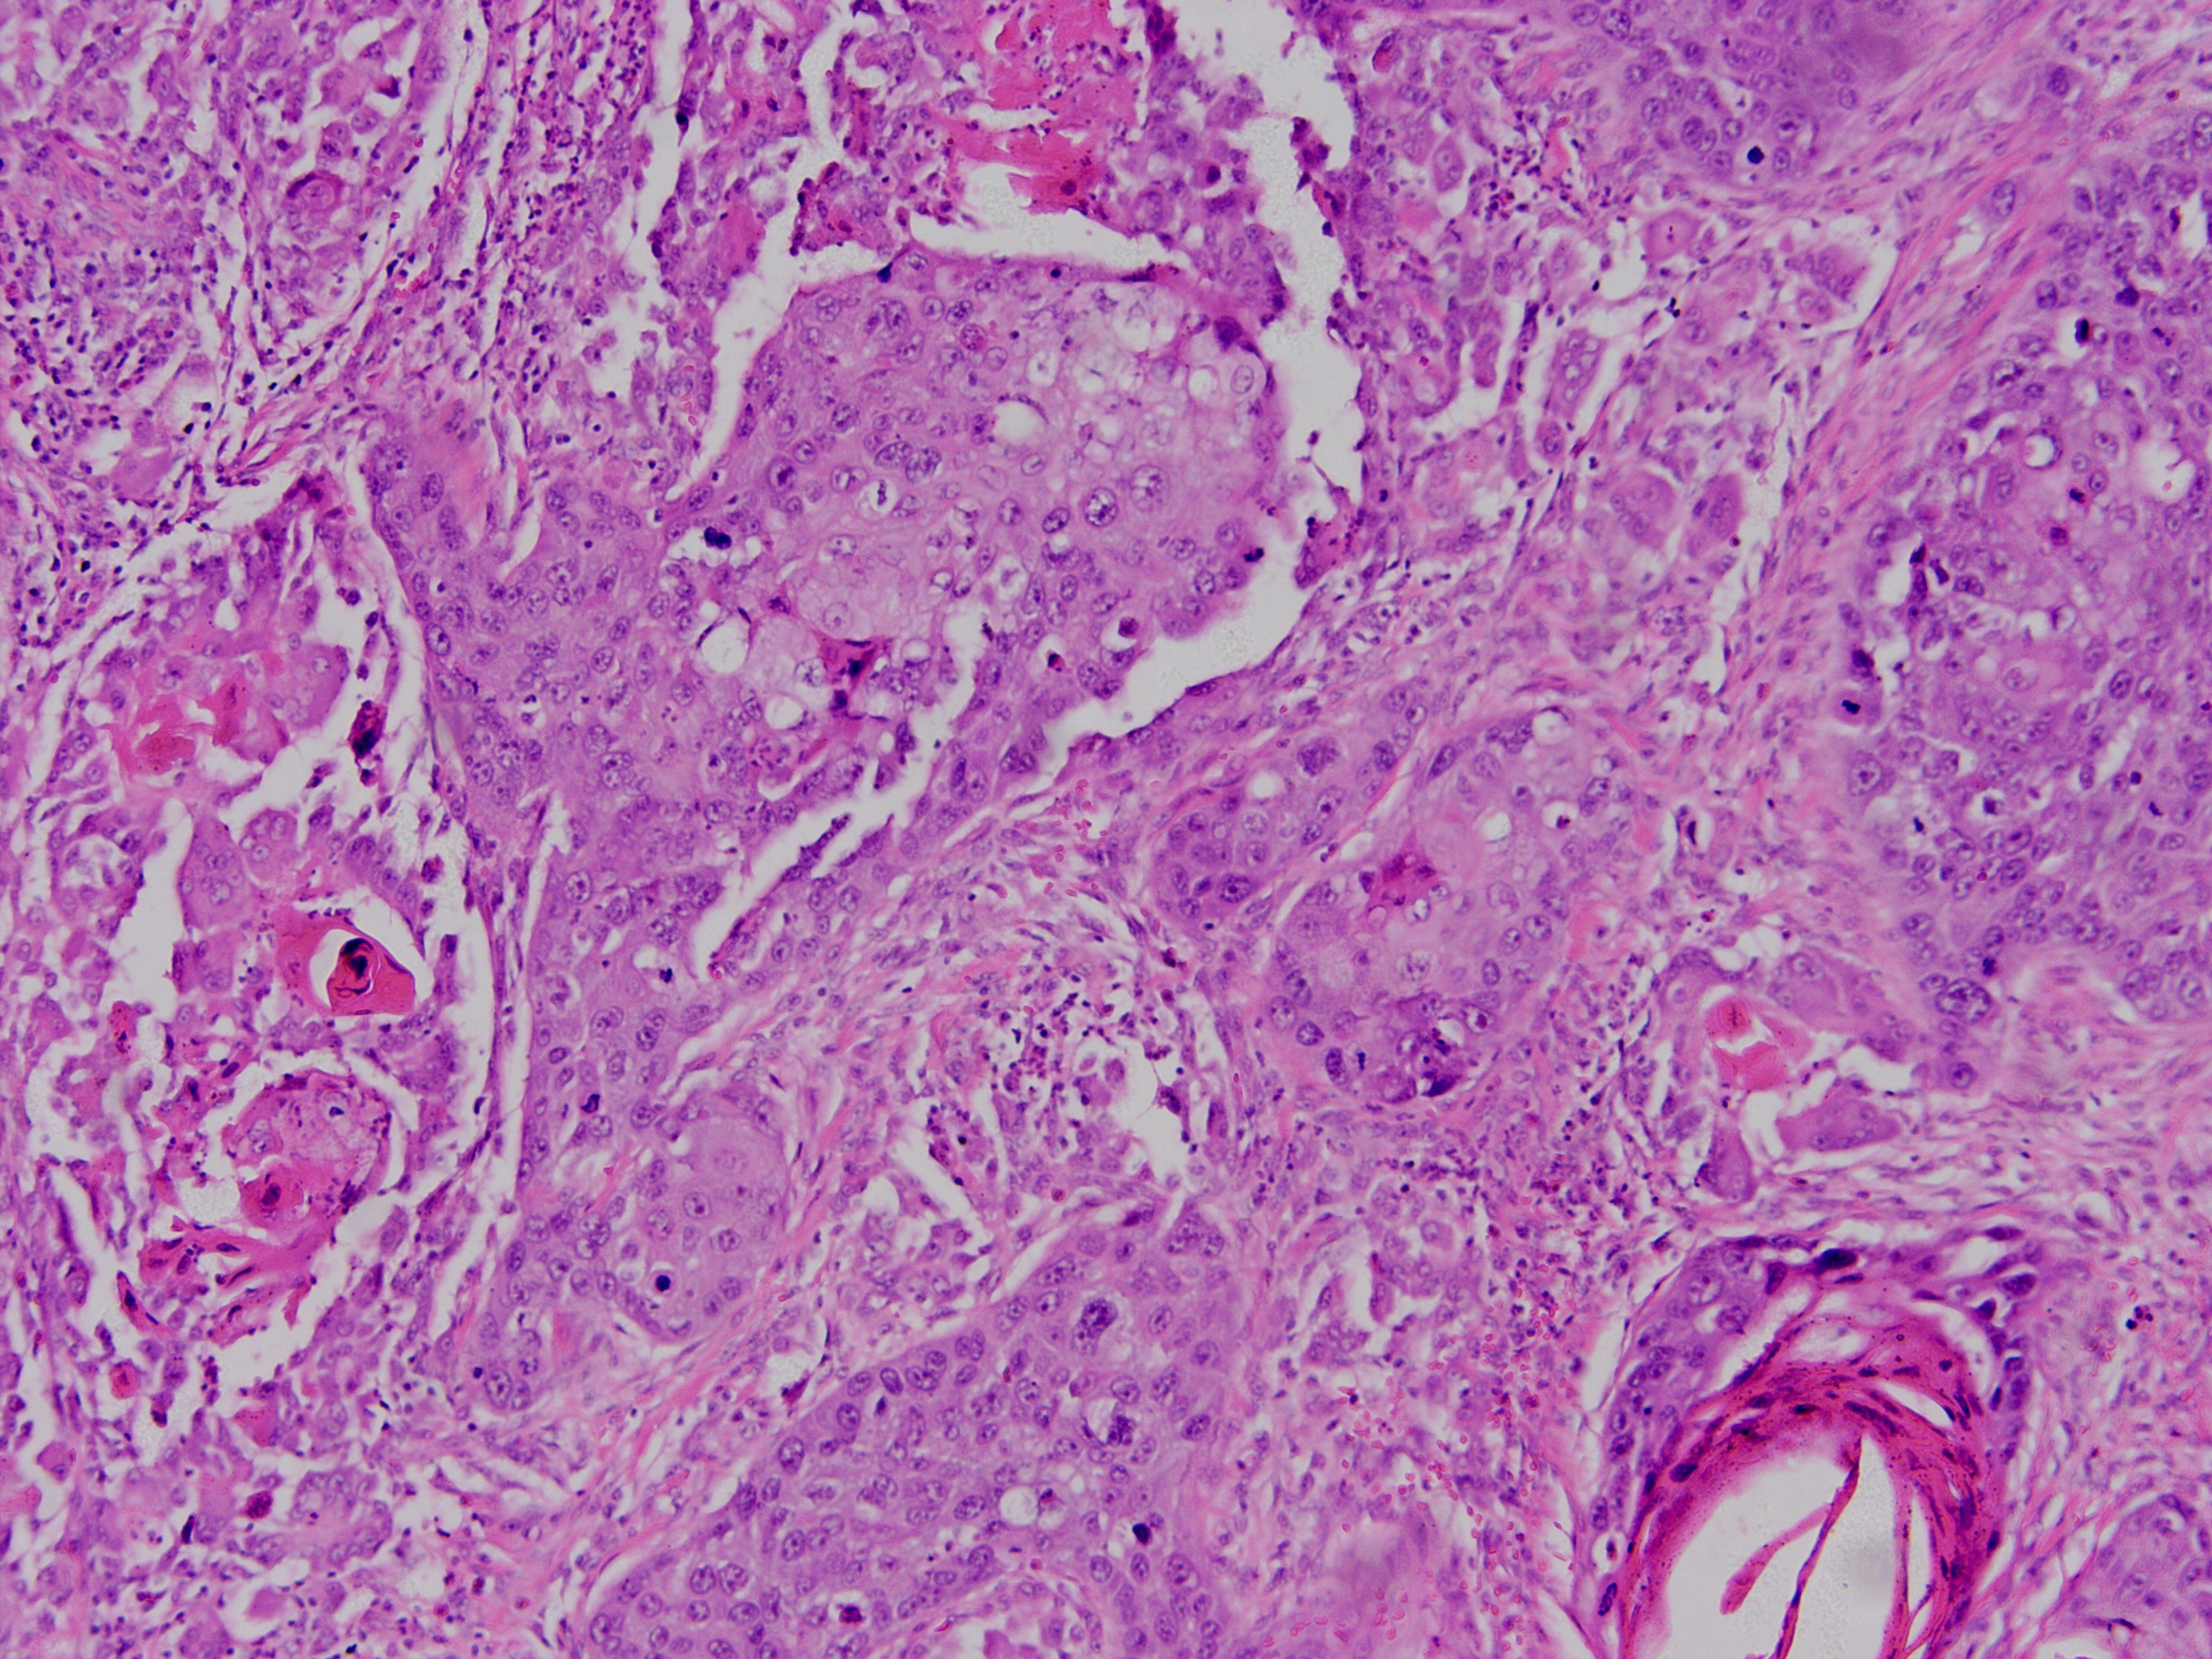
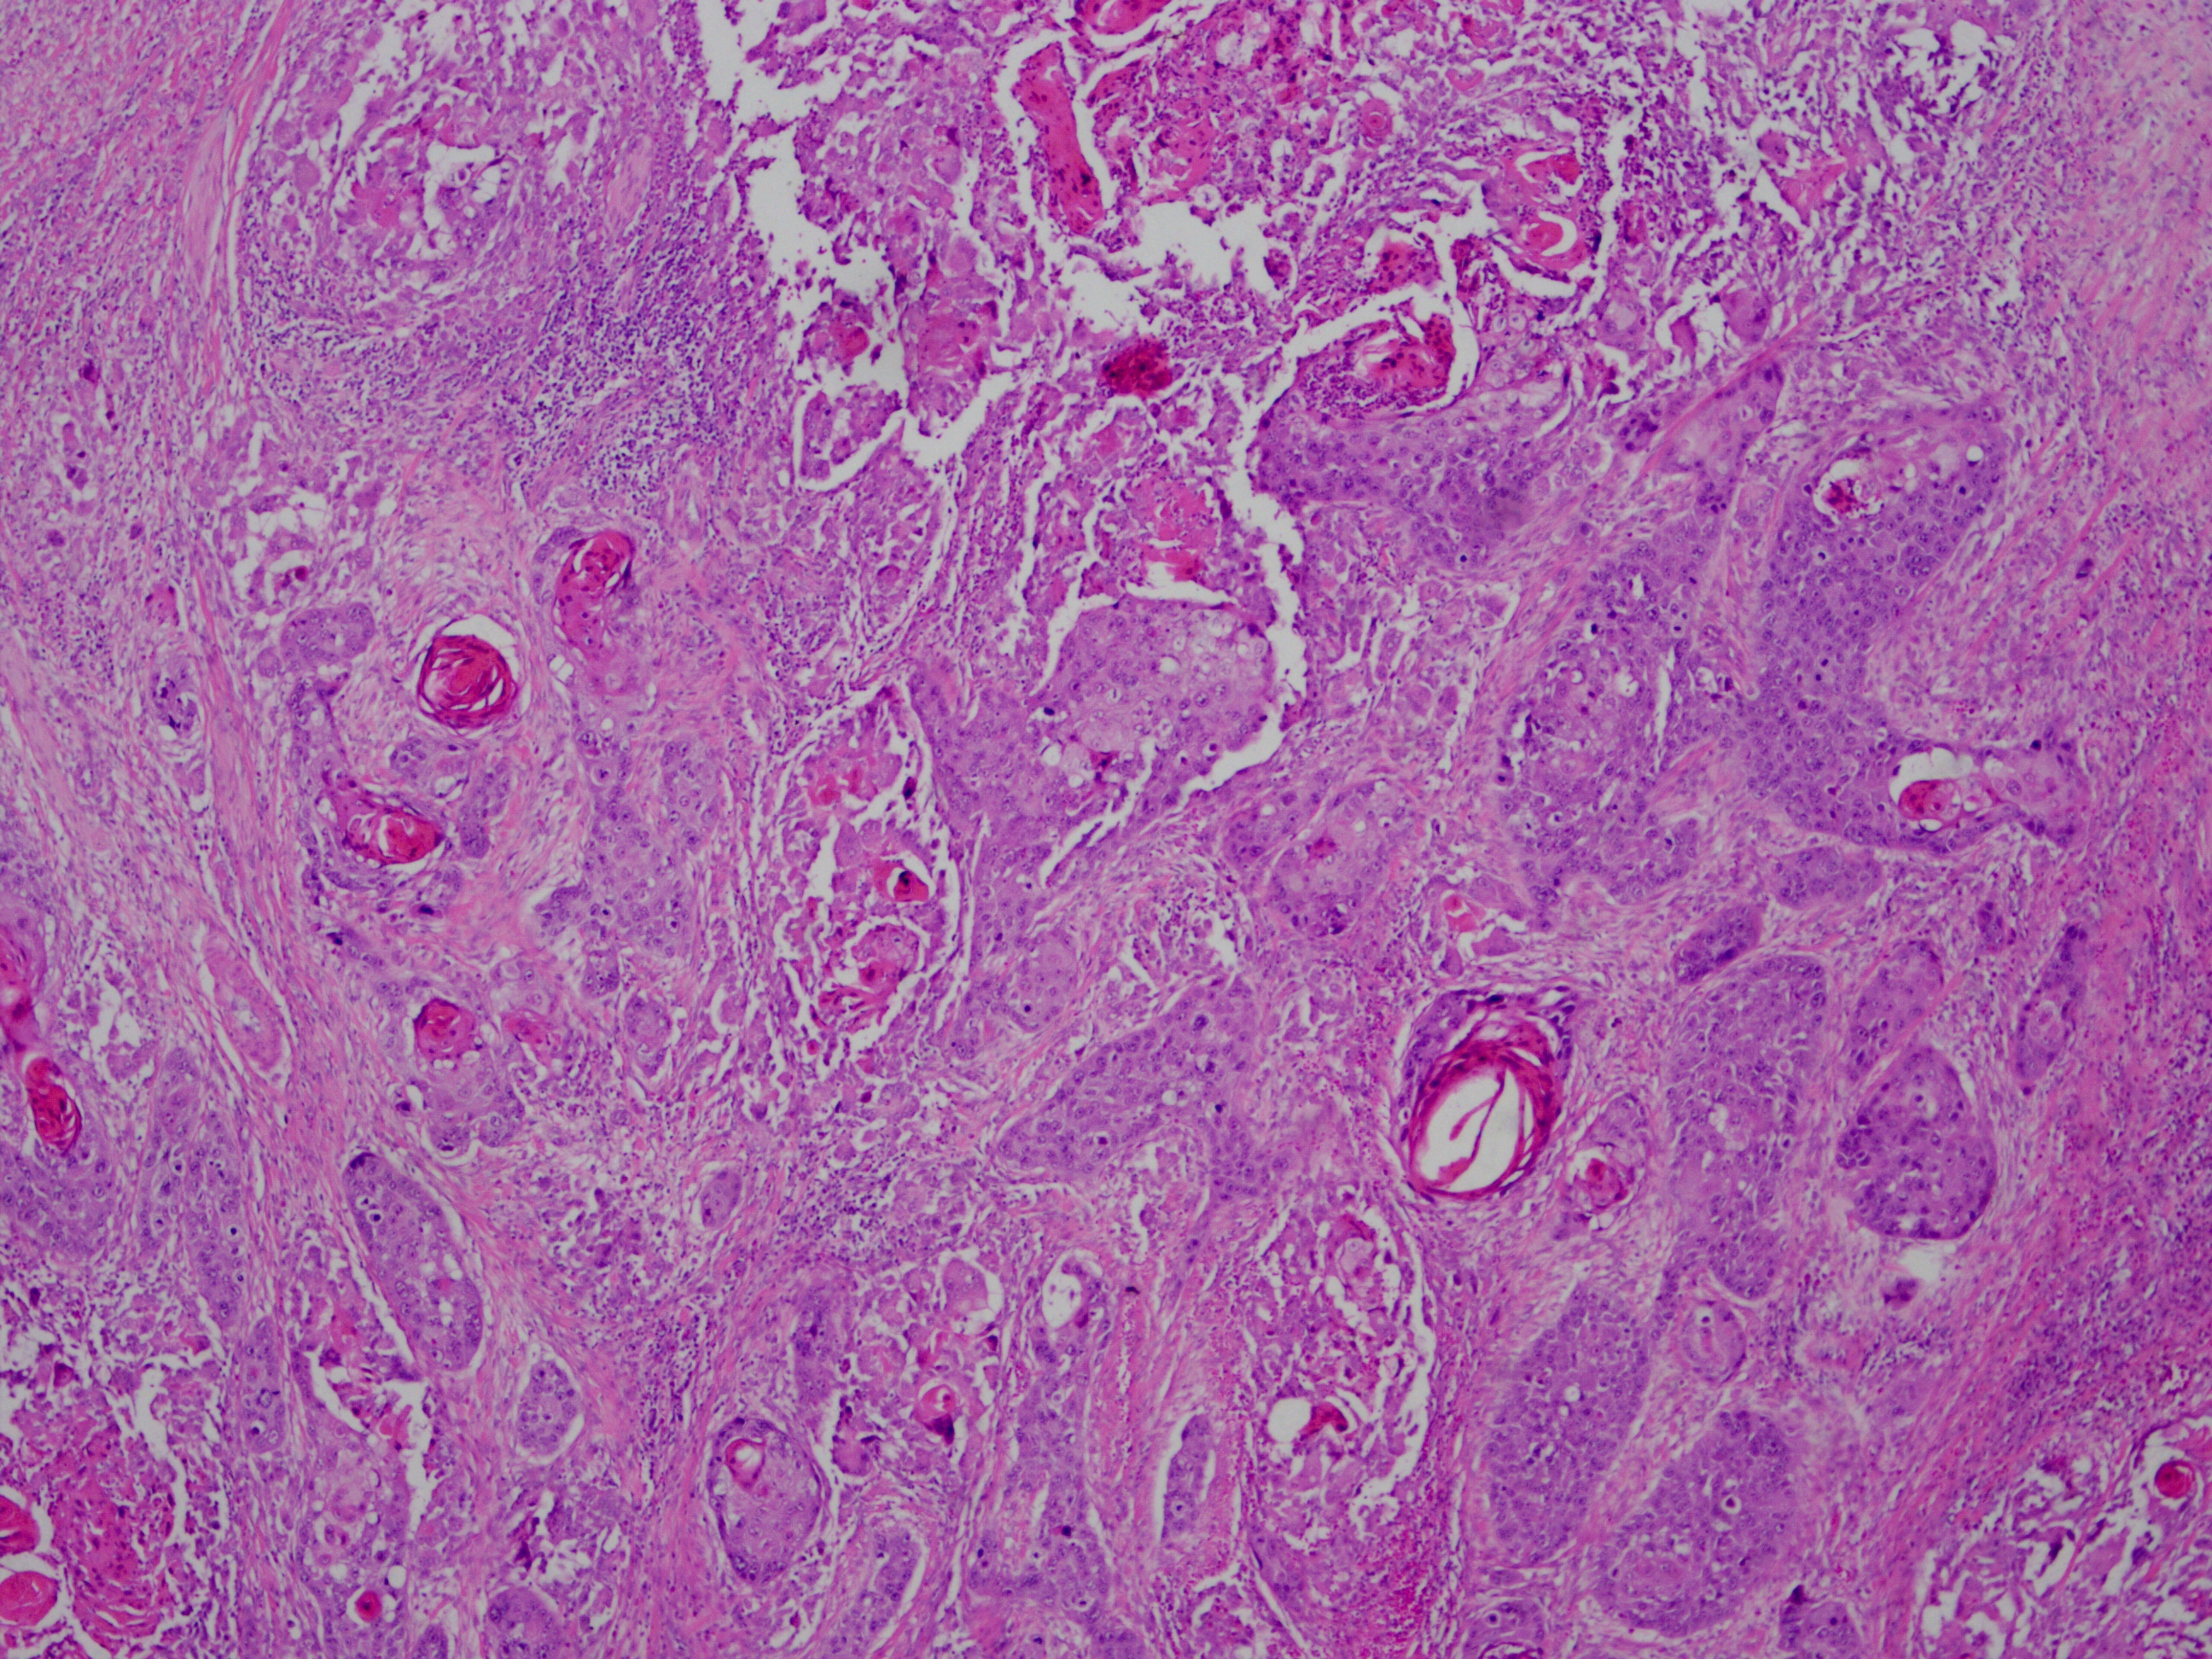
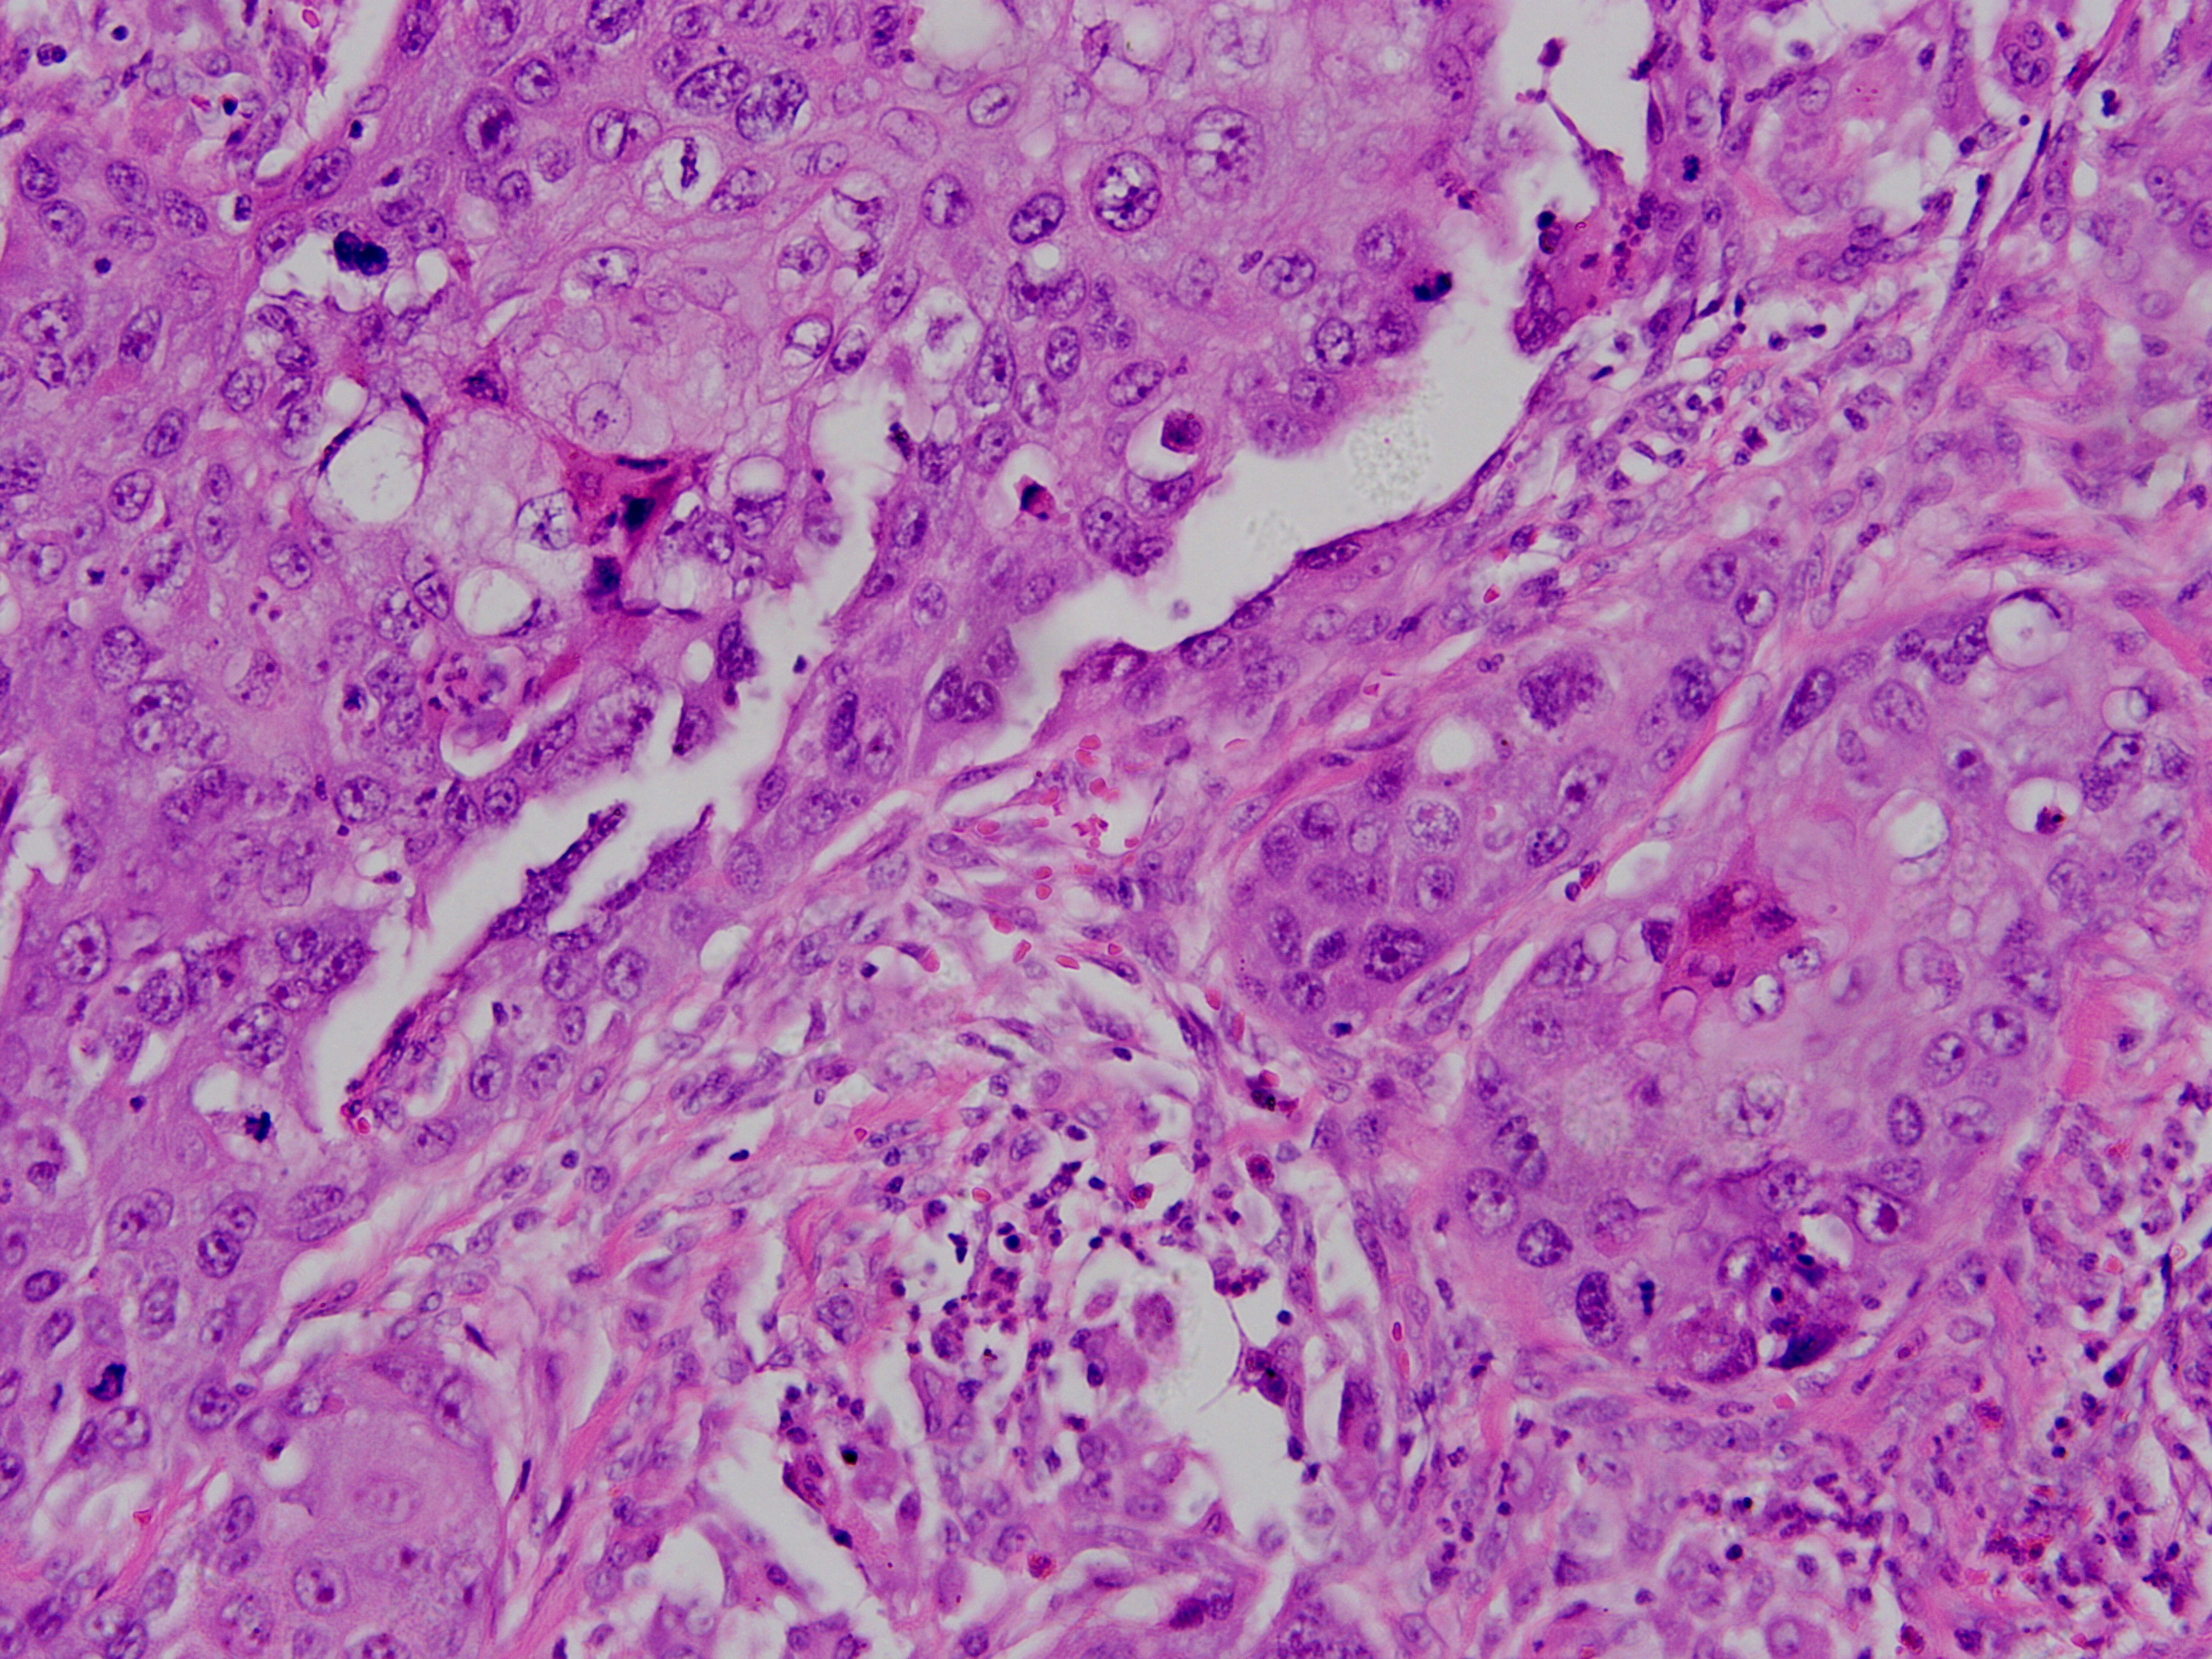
Paraffin section from the oral cavity or oropharynx, H&E: three microscope photos from the tumor core with objectives of 10×, 4× and 20×, in that order.
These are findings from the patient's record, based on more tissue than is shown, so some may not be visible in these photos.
The recorded diagnosis is moderately differentiated squamous cell carcinoma. The record shows no perineural invasion (PNI), vascular invasion or lymph node metastasis. The surgical margin was clear of tumor.